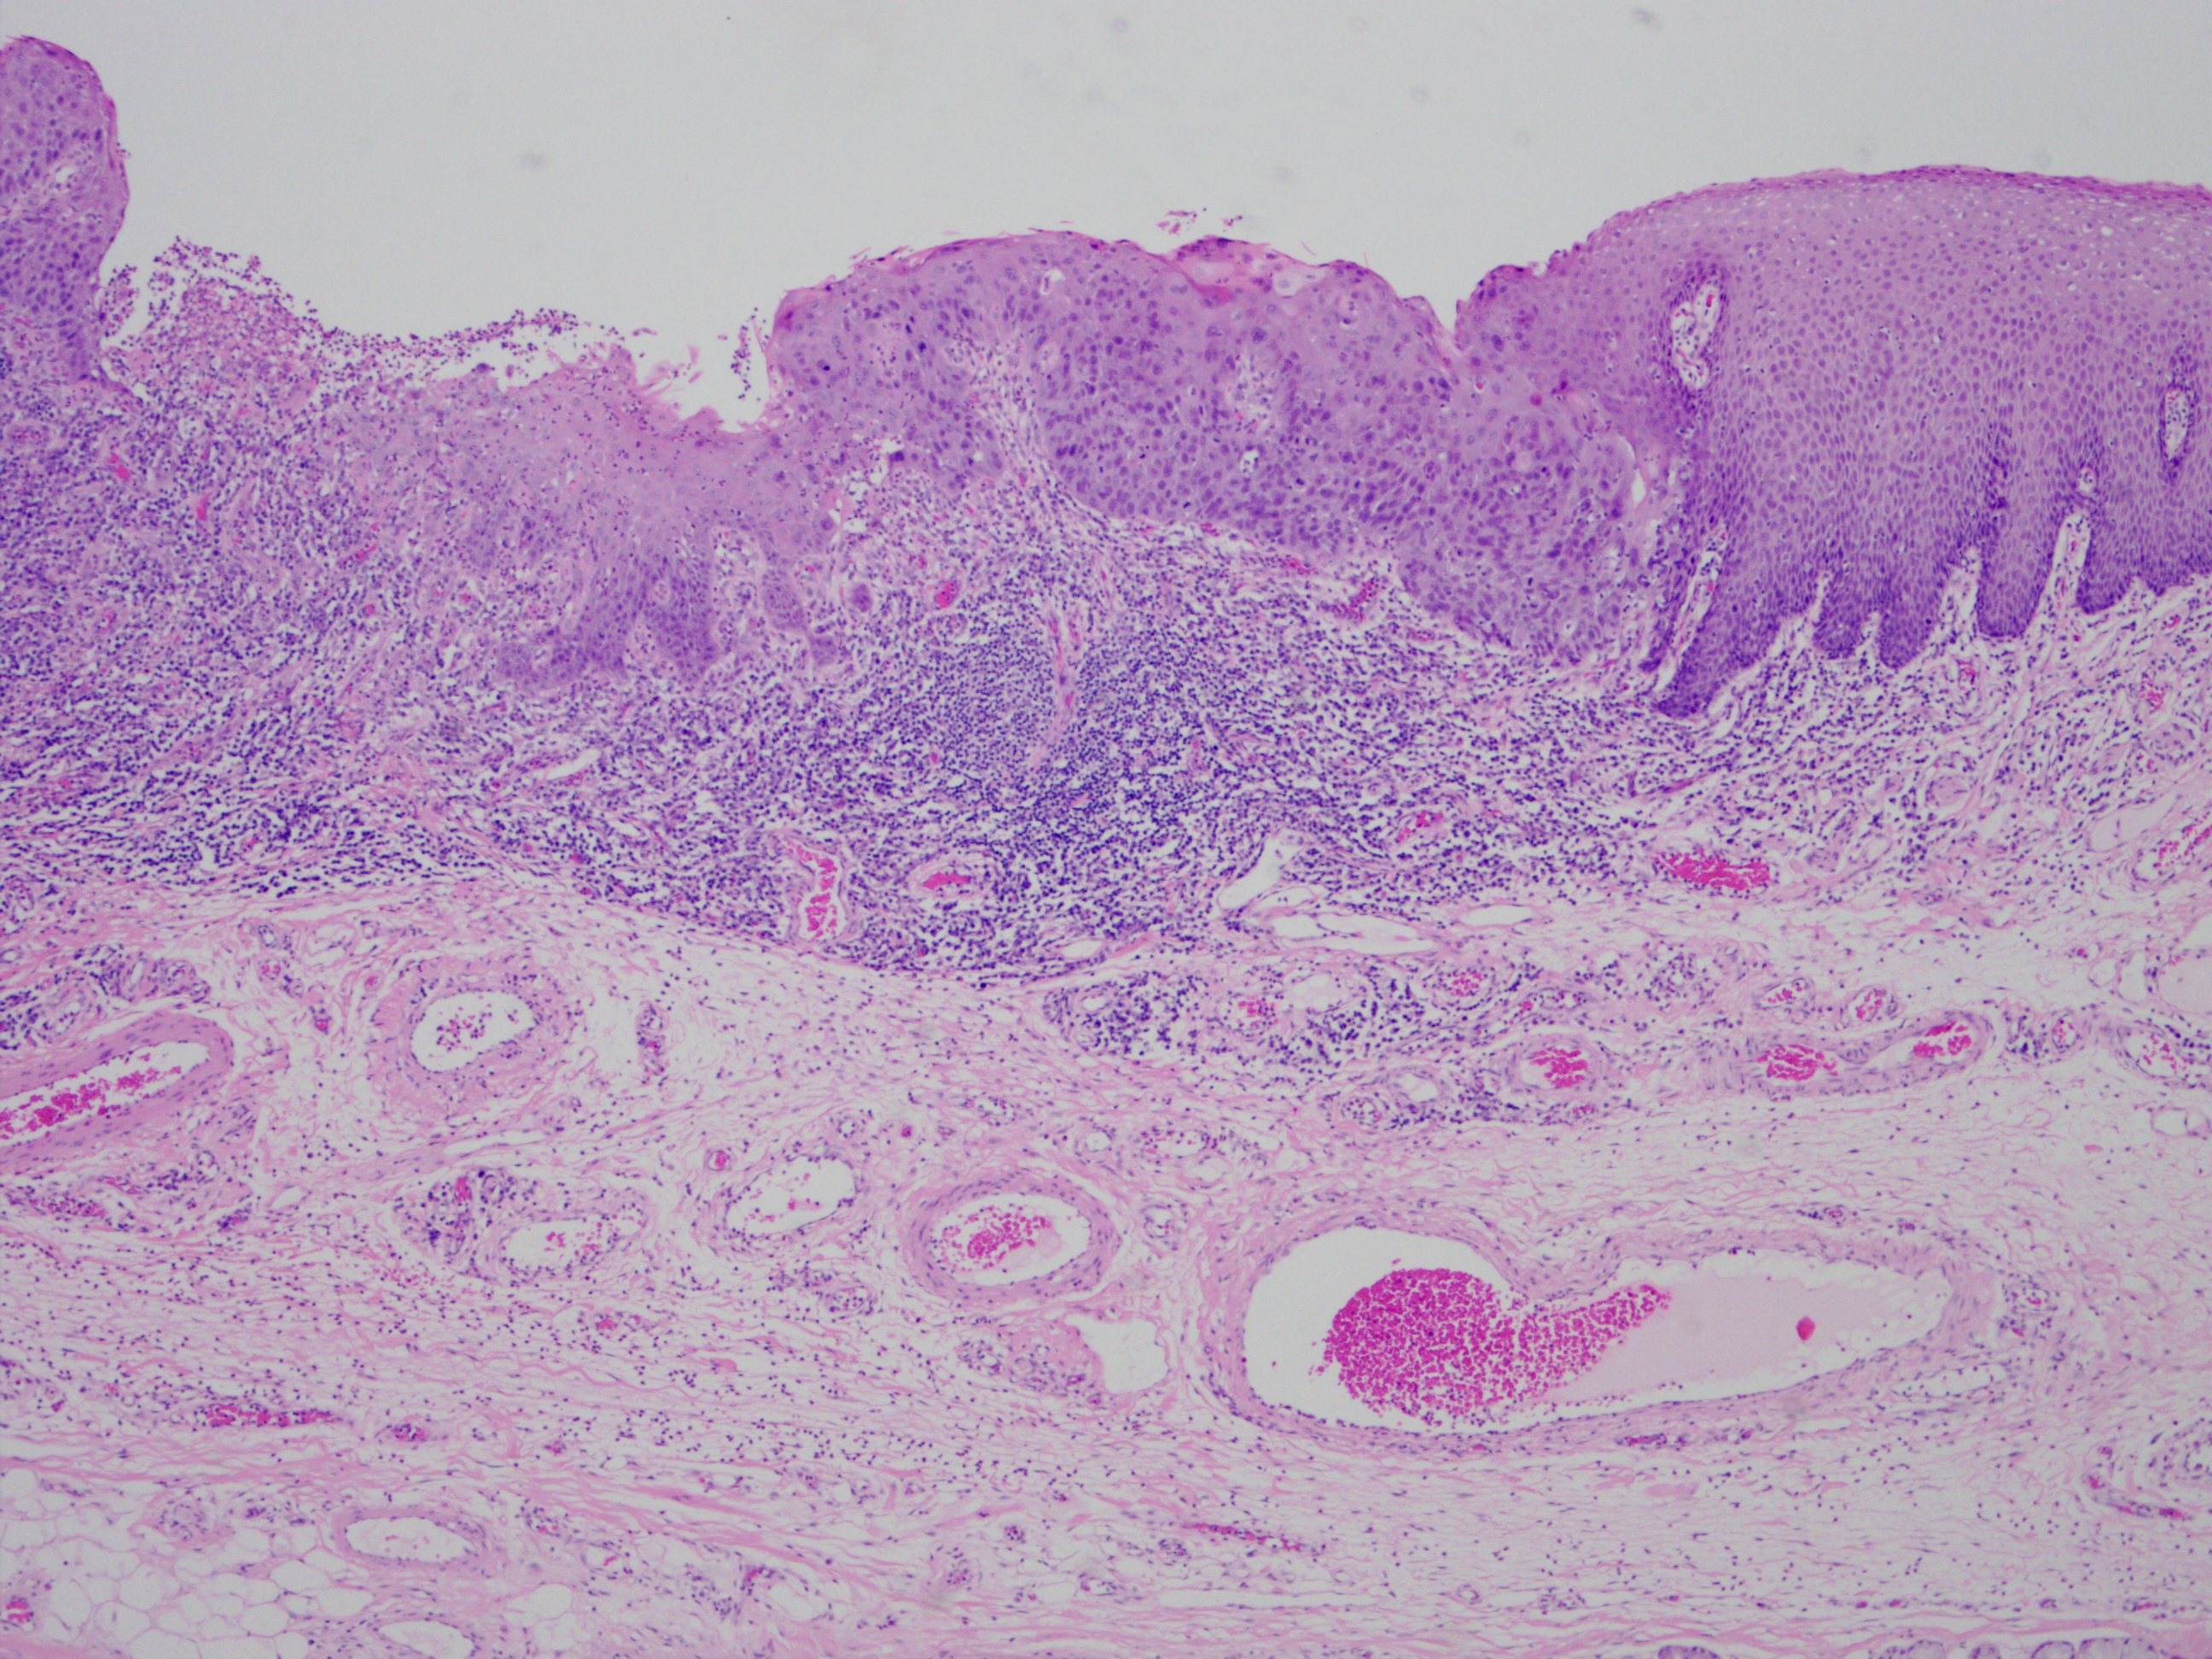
View 1: 4x objective.
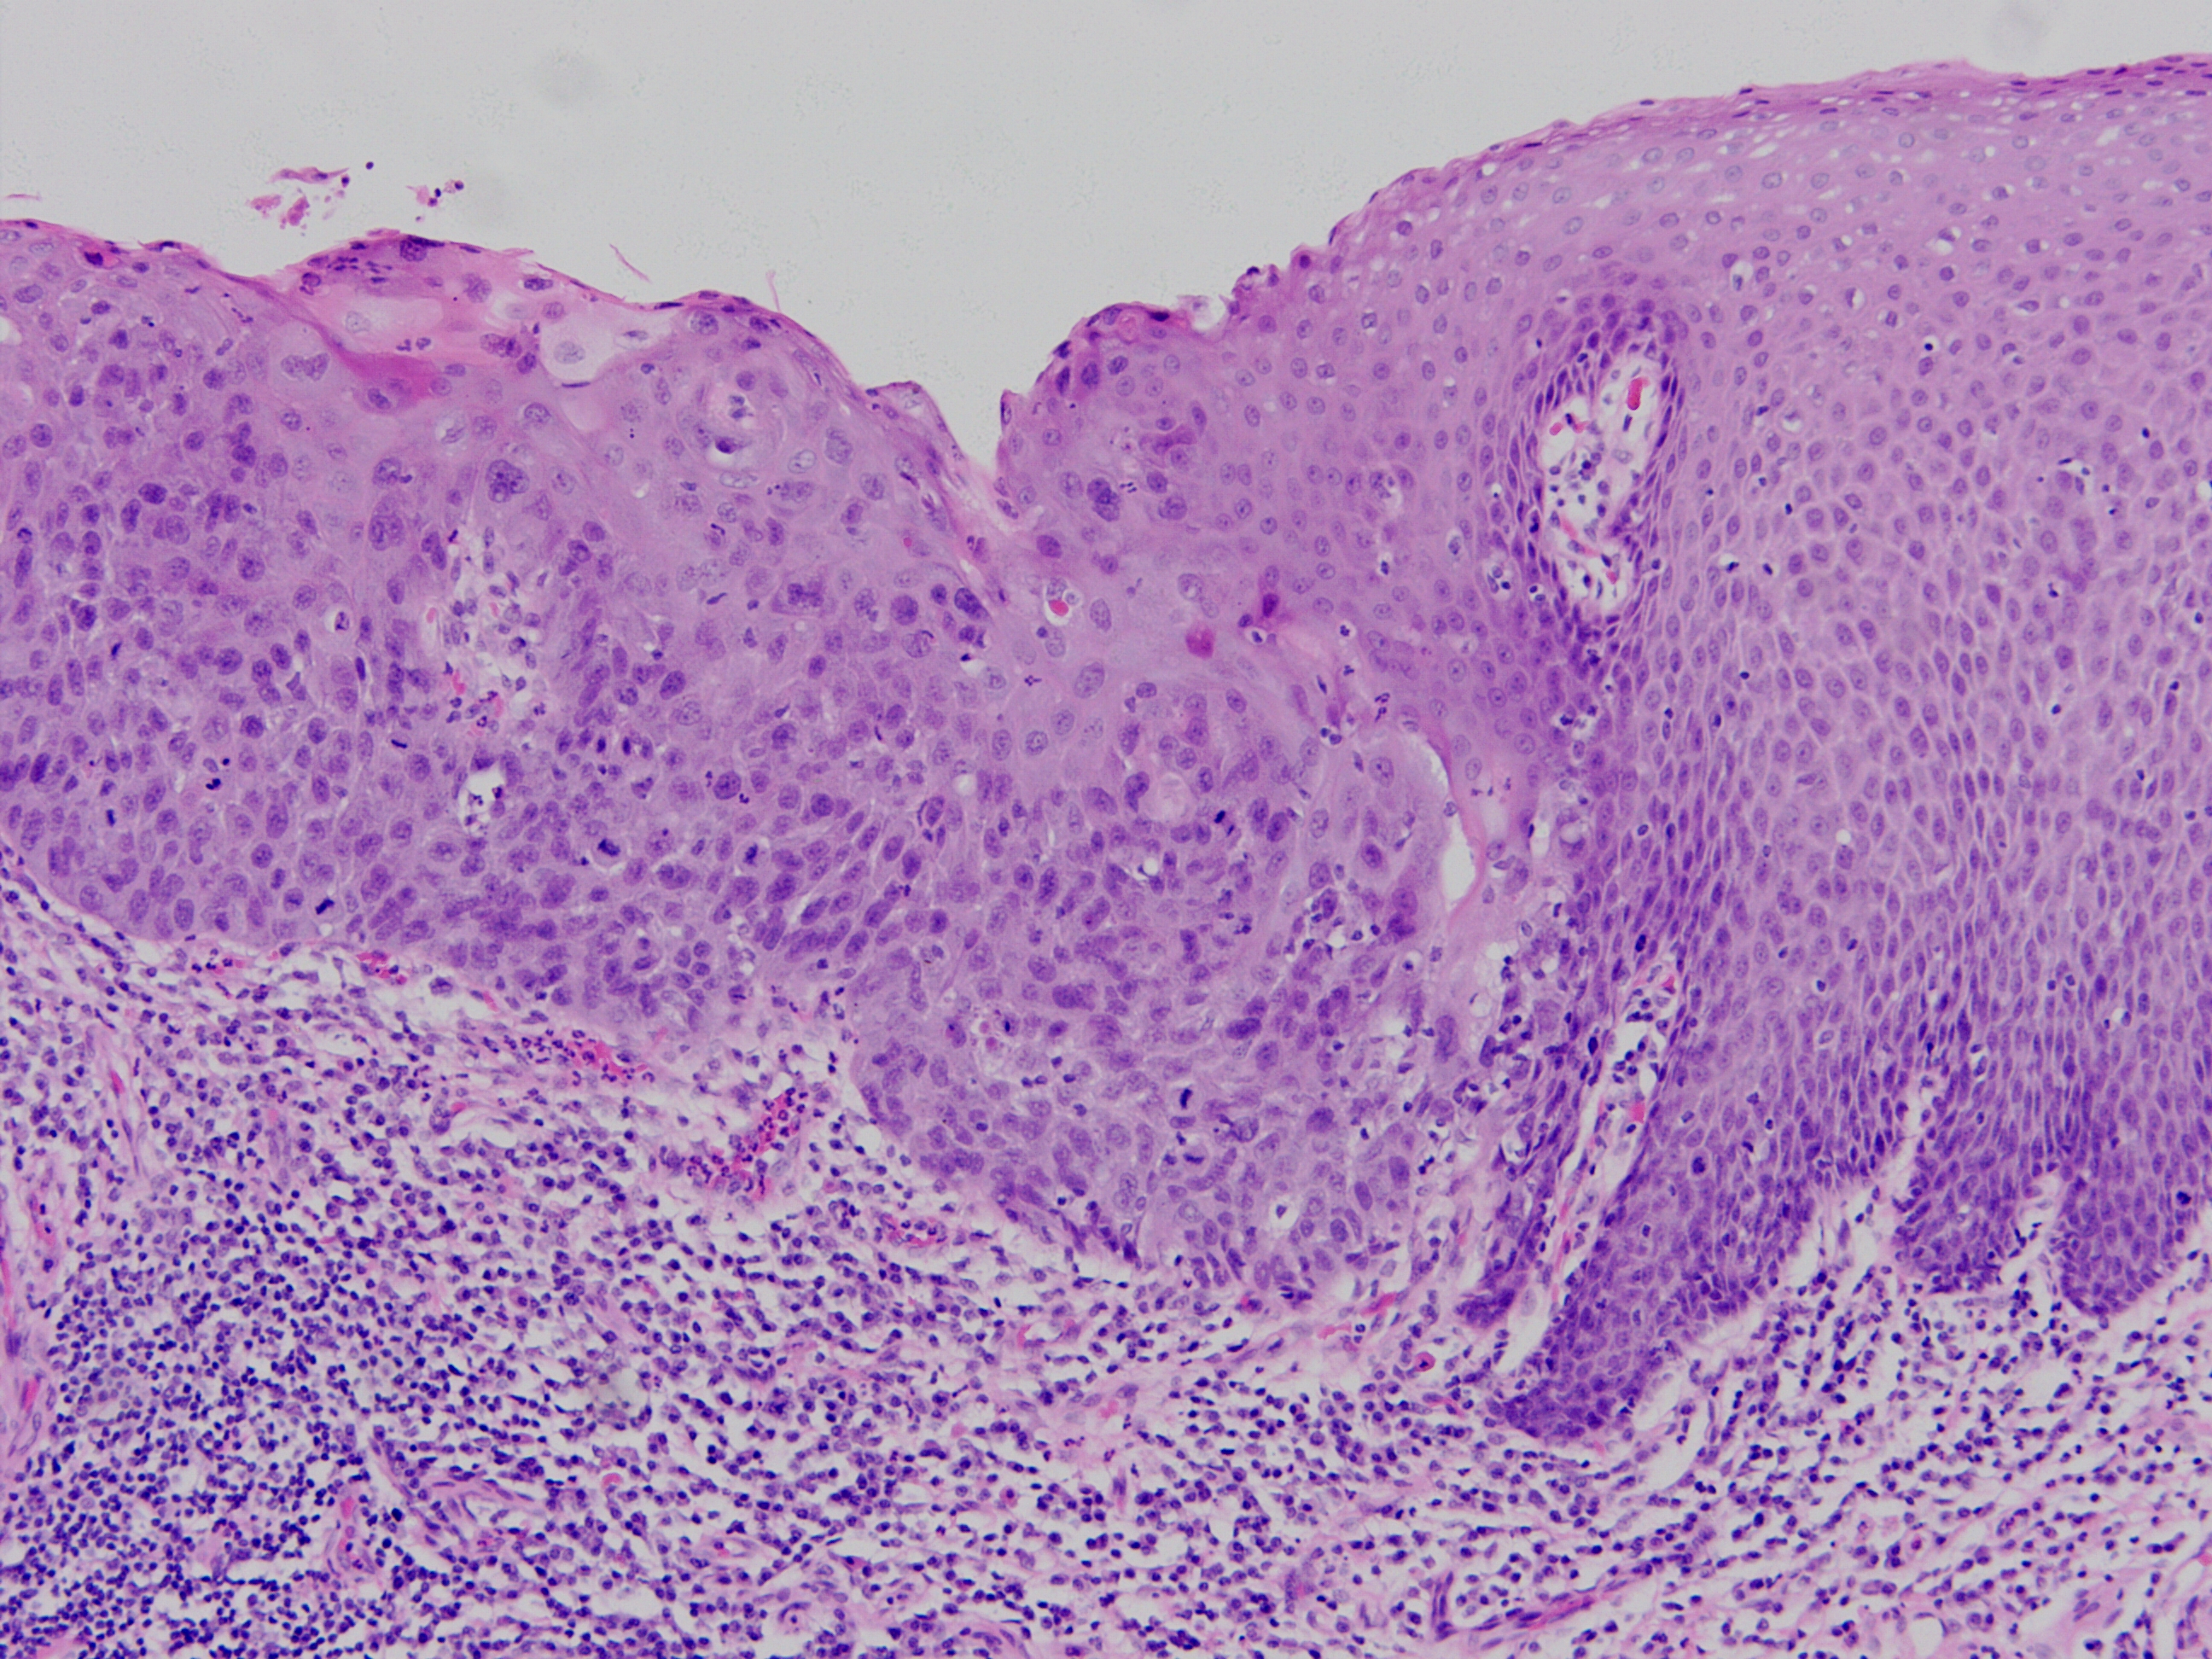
View 2: 10x objective.
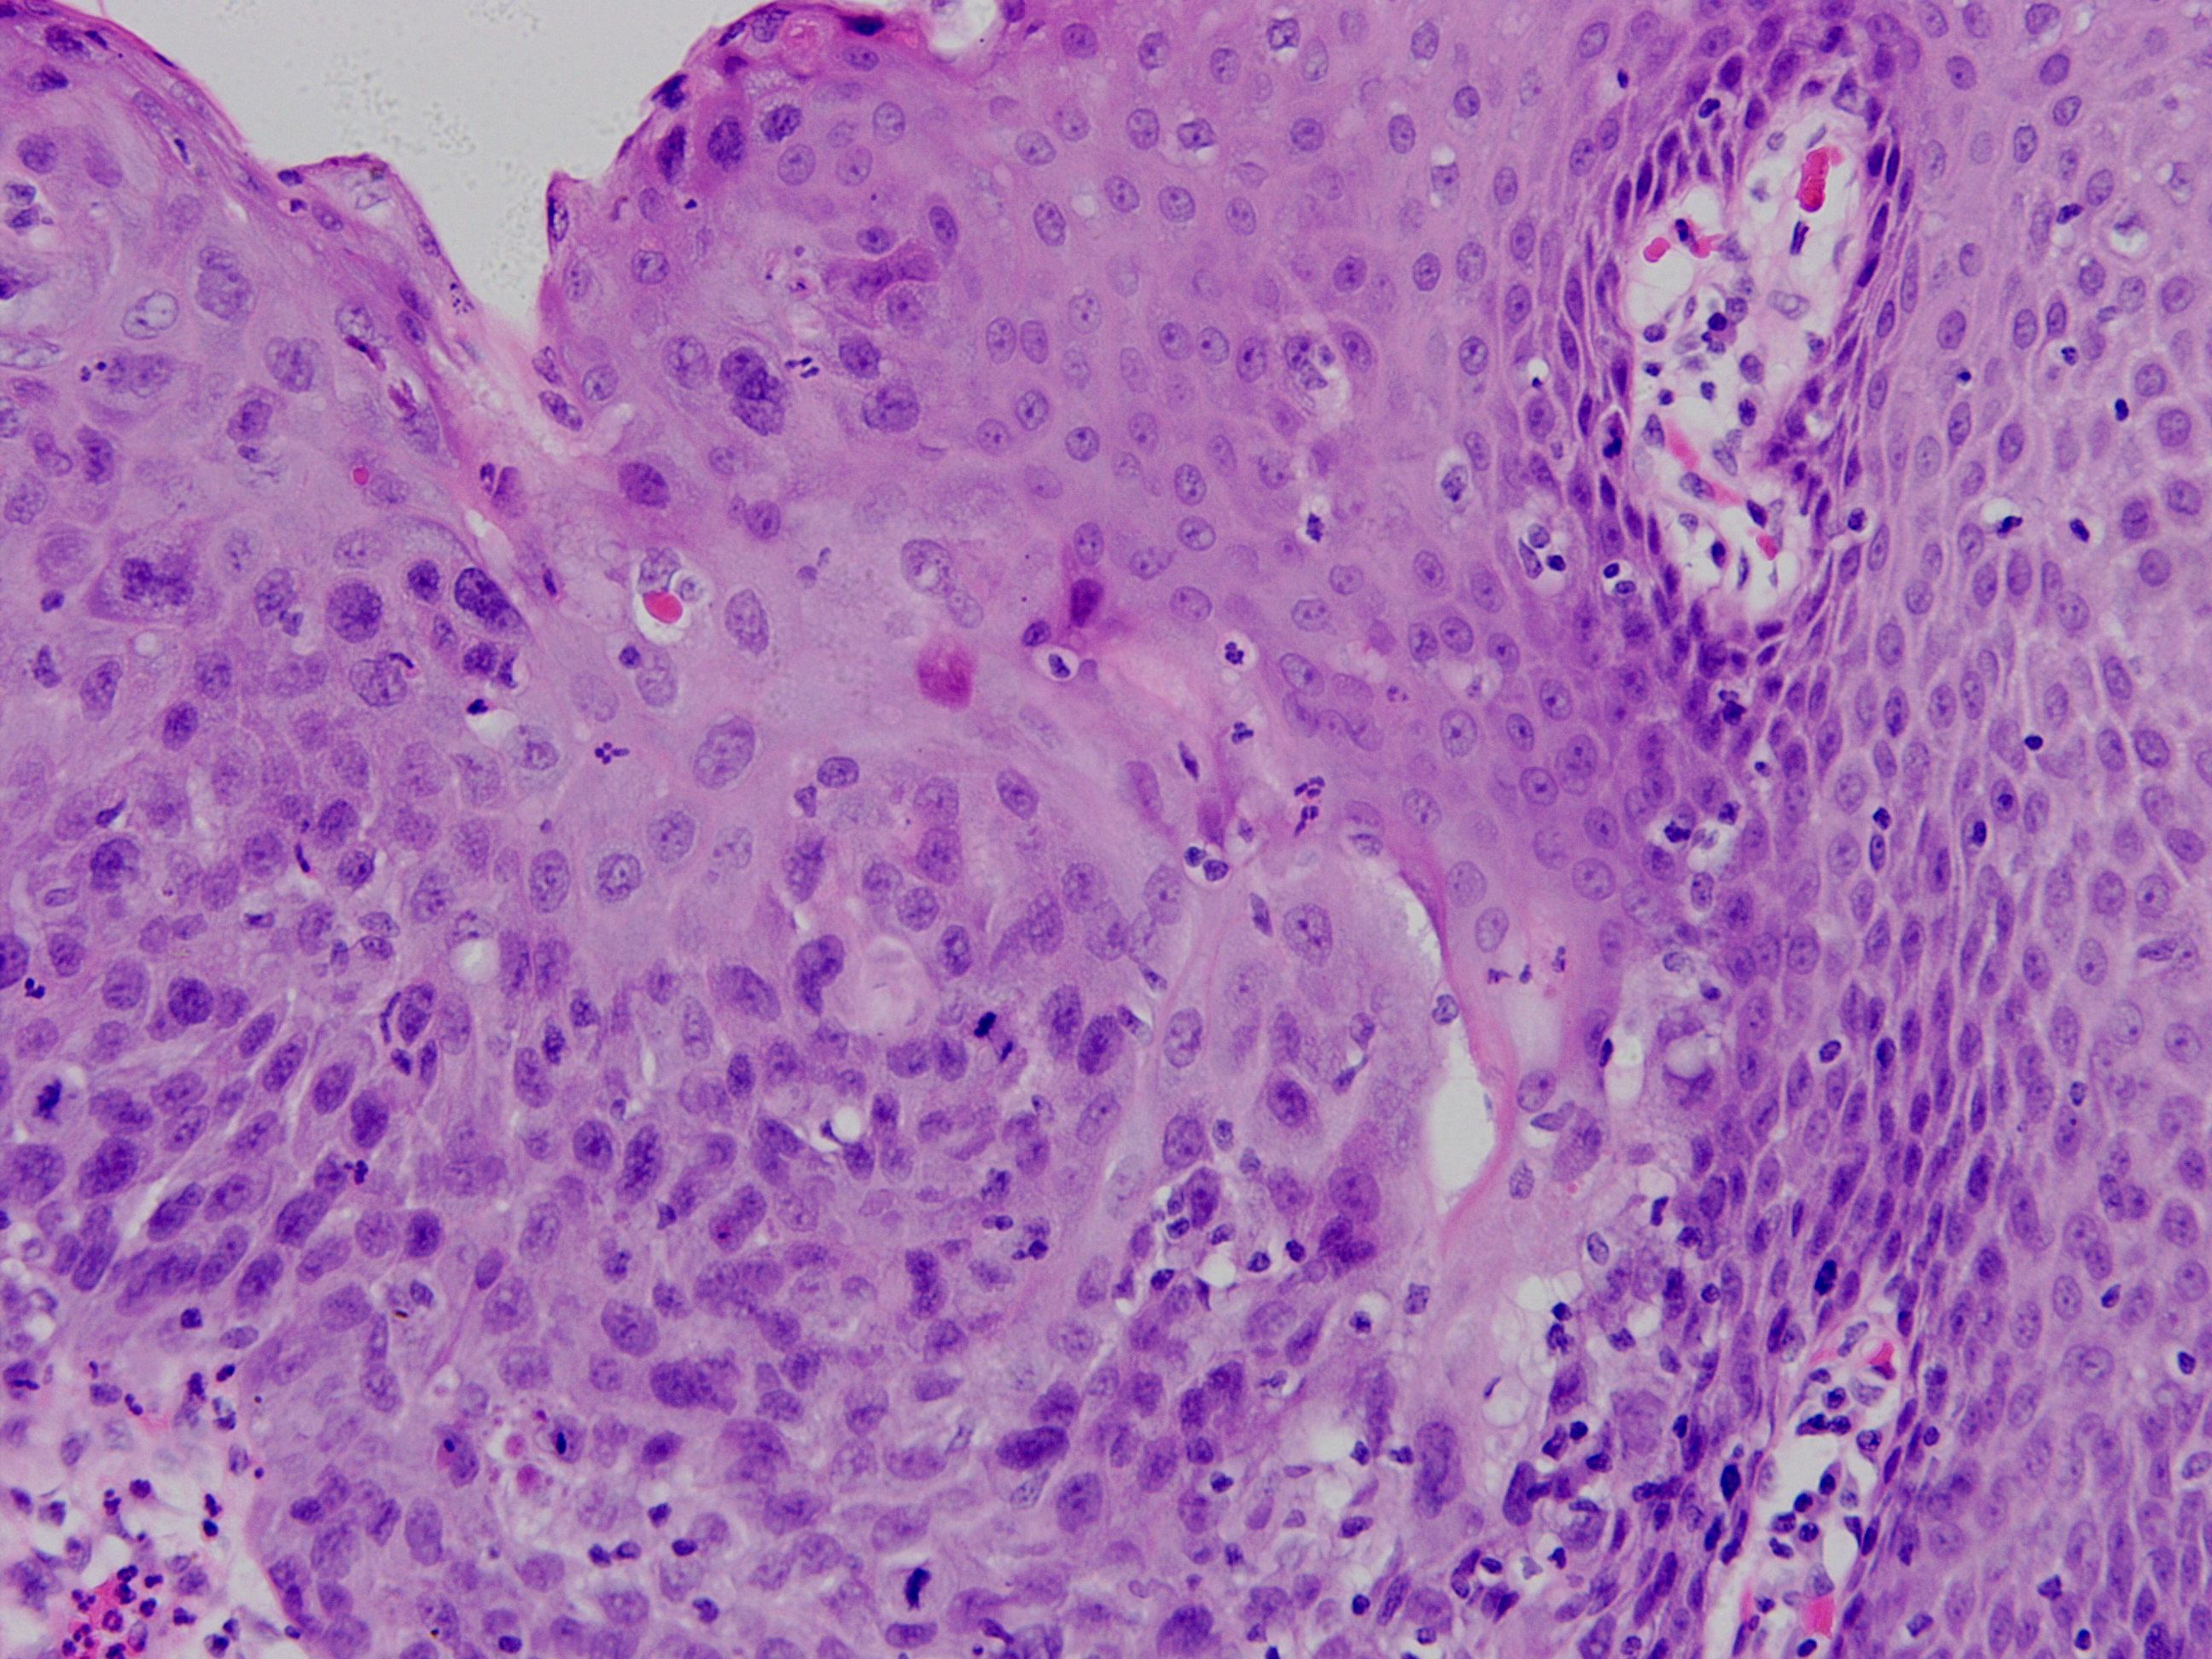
View 3: 20x objective.
Histology of a lesion of the tongue (H&E). The pathologist photographed the lesion.
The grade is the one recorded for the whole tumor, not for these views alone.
{"diagnosis": "oral squamous cell carcinoma", "differentiation": "moderately differentiated"}